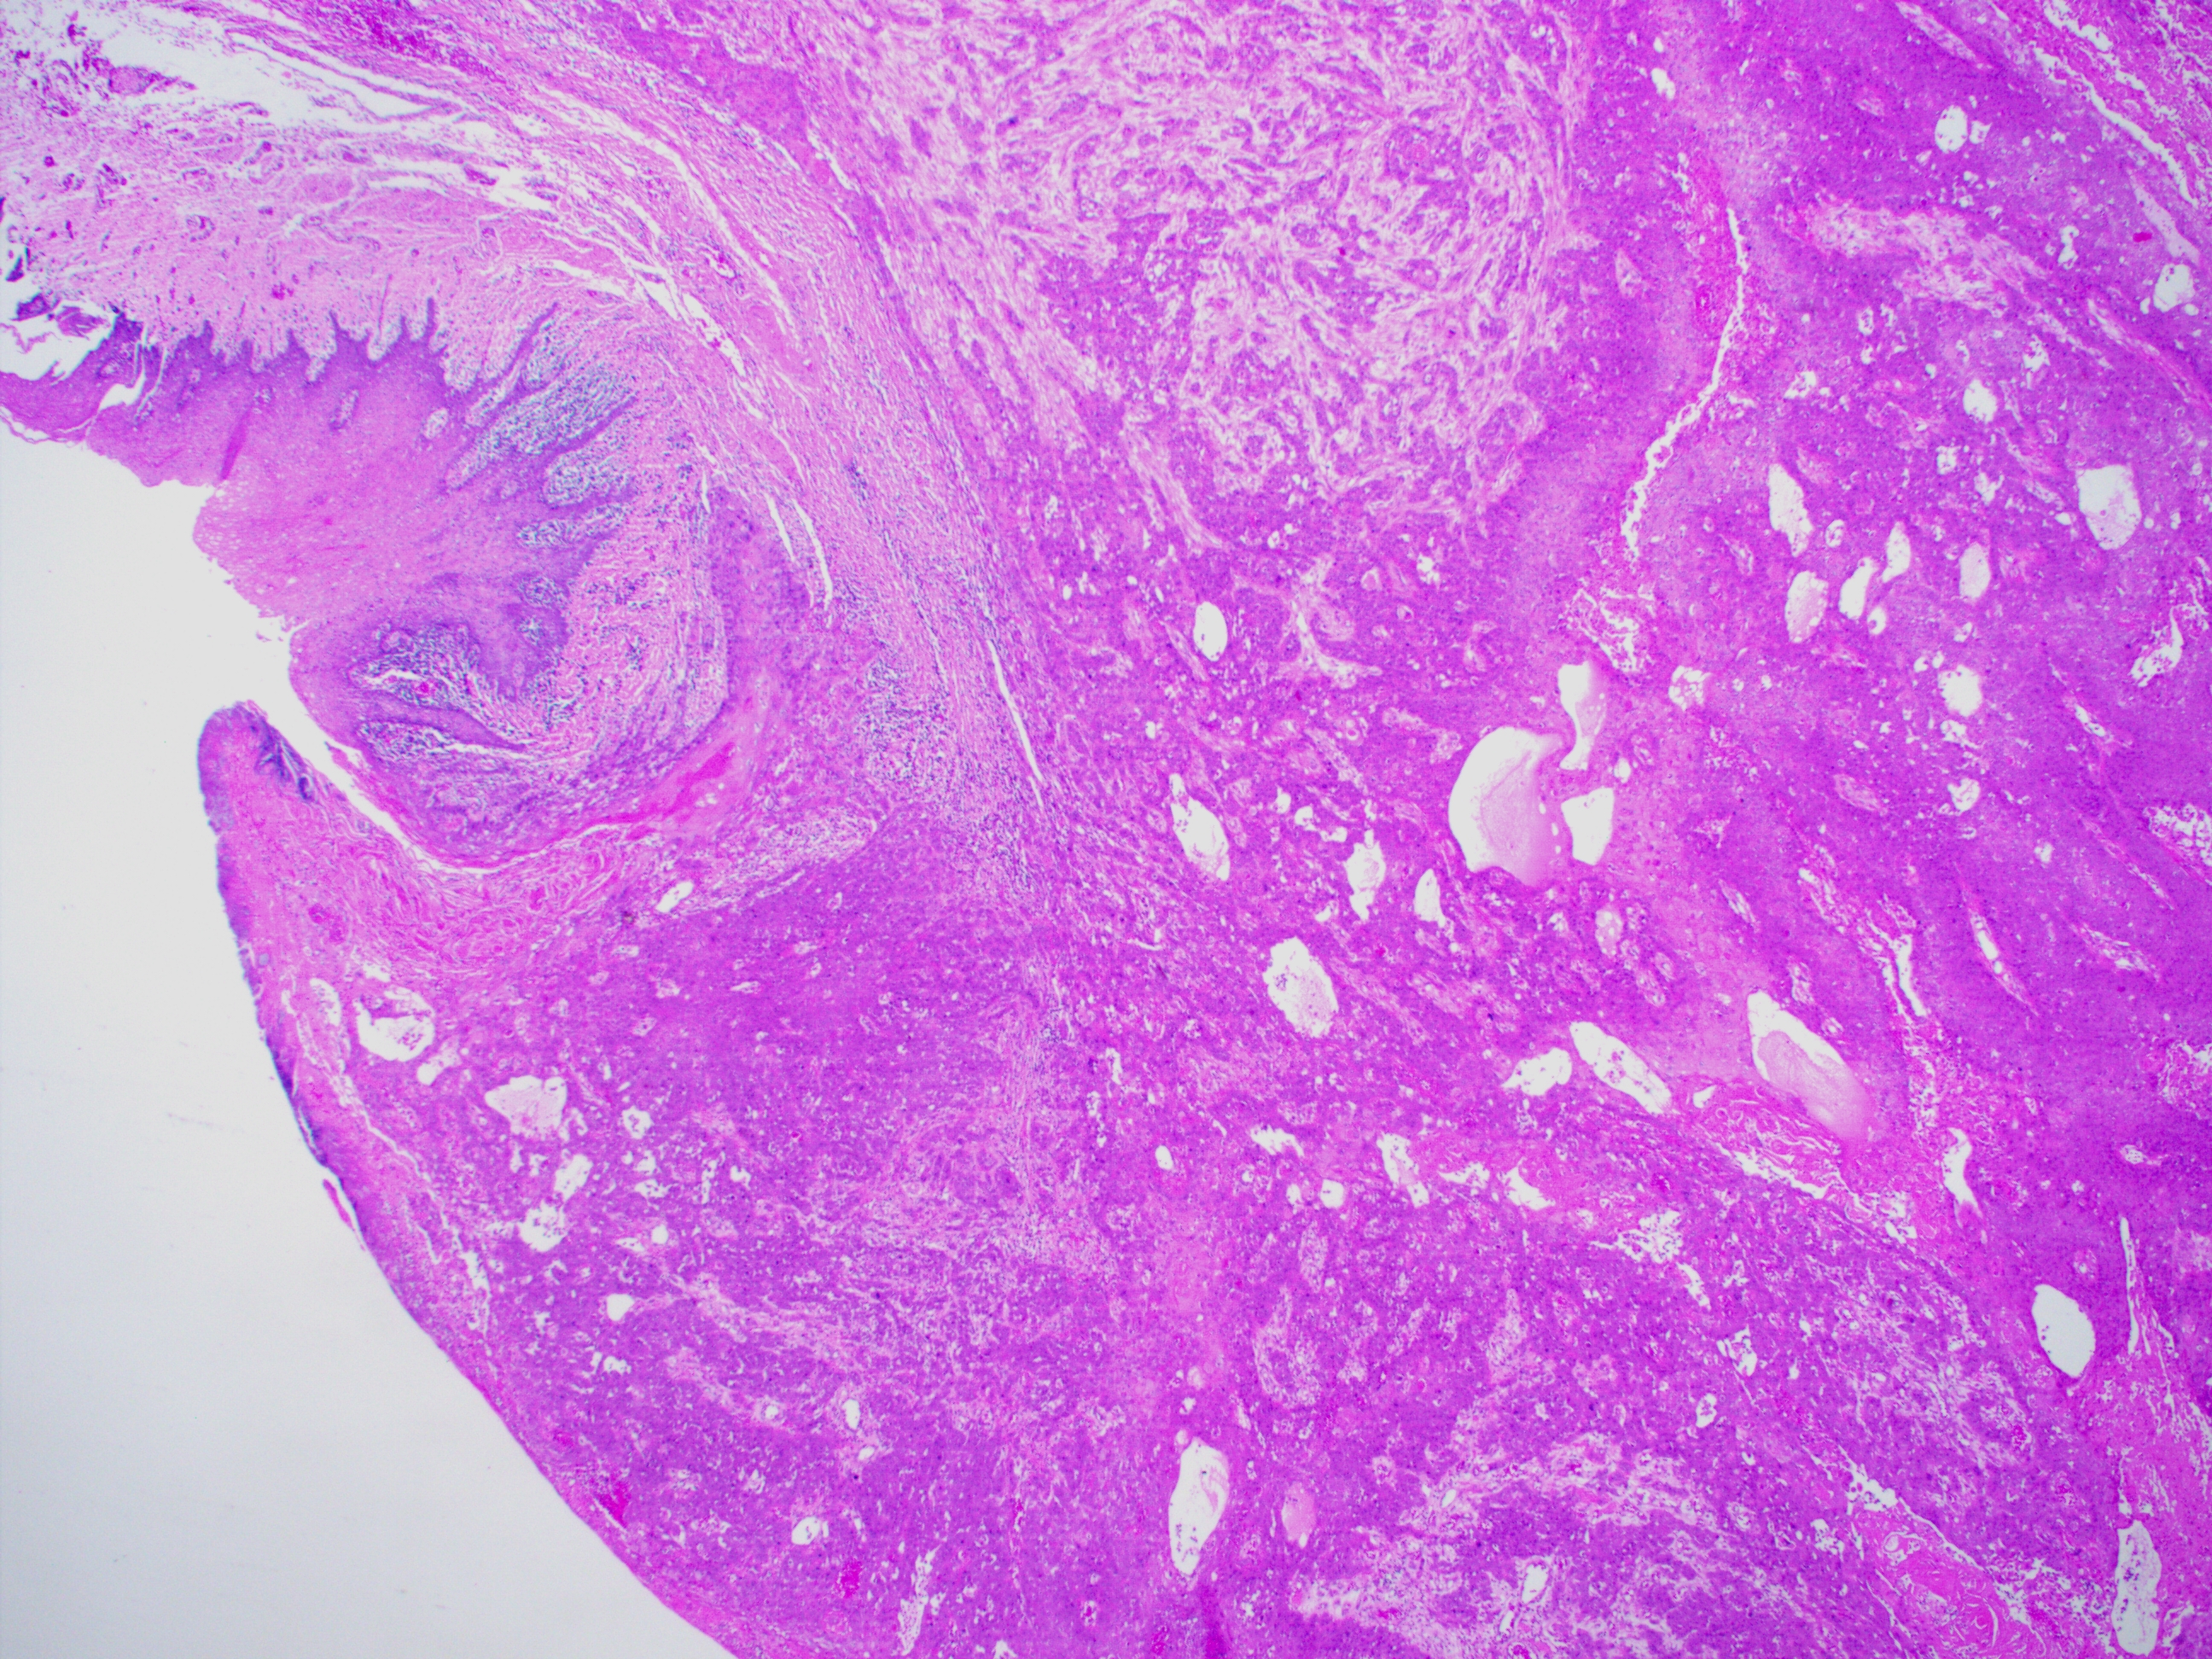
Figure 1. H&E, ×20.
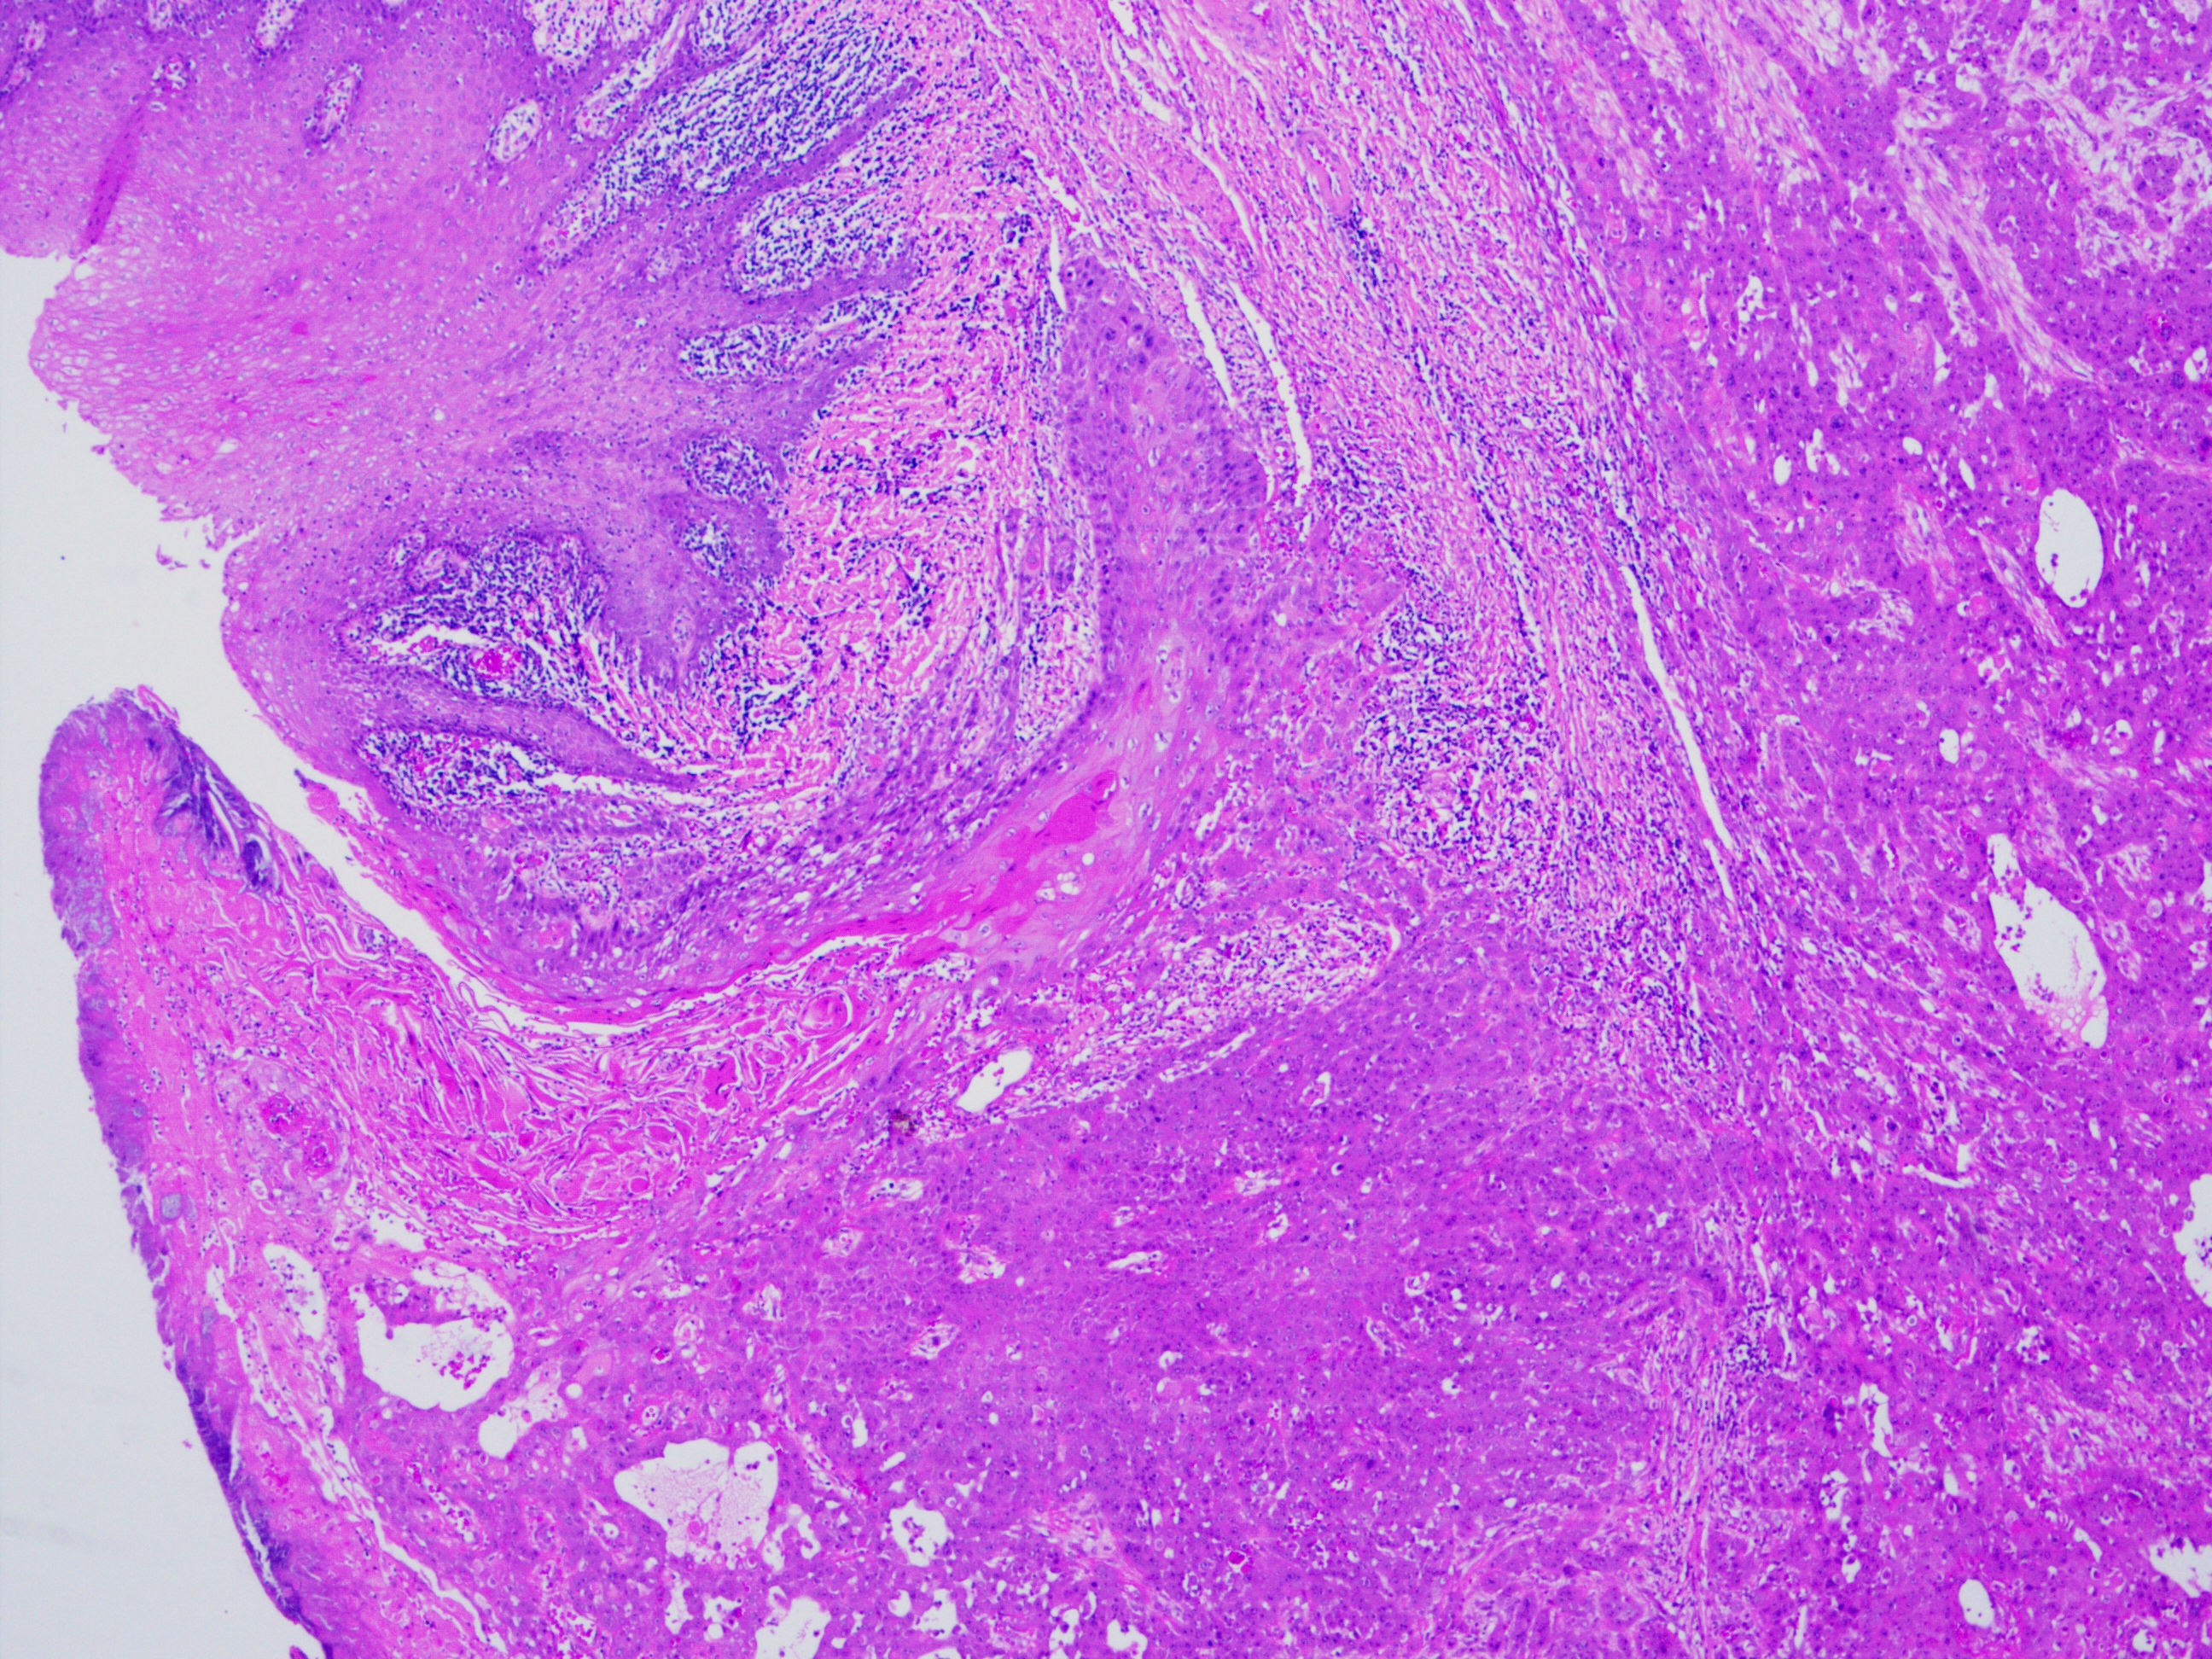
Figure 2. H&E, ×40.
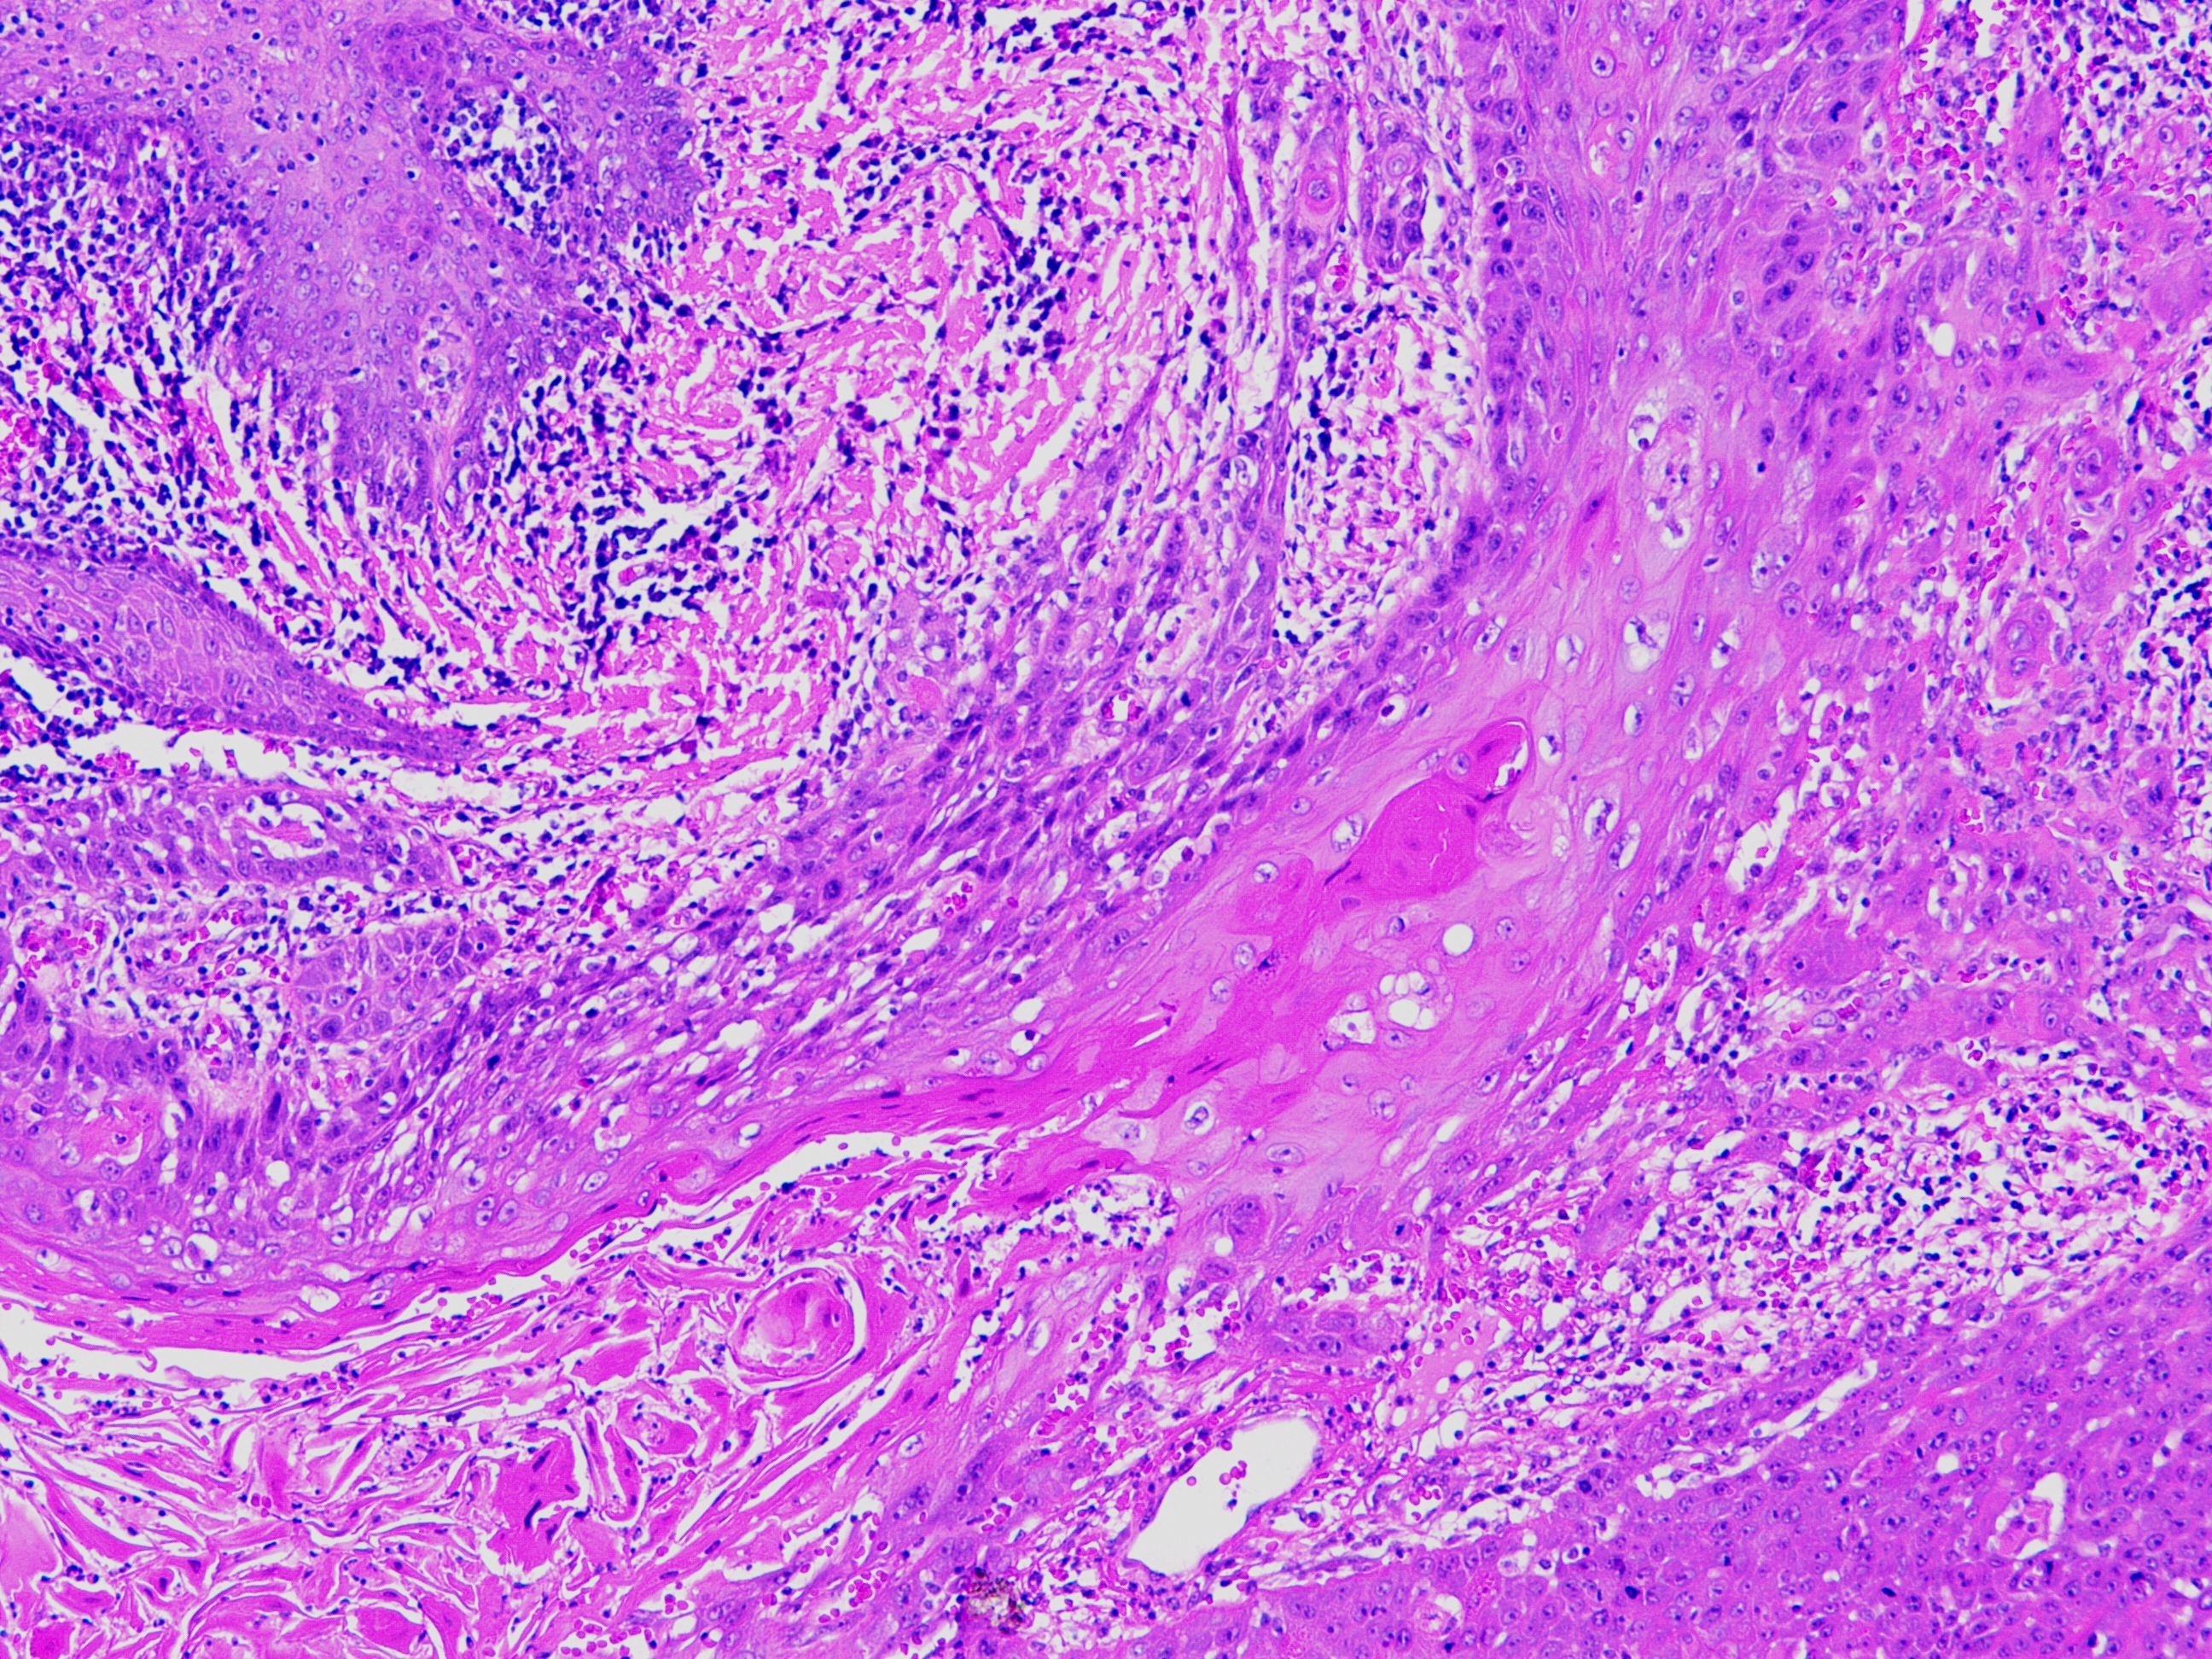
Figure 3. H&E, ×100.
Paraffin section from the gingiva or jaw, H&E: three microscope photos from the tumor.
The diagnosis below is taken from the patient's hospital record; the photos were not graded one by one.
{"diagnosis": "oral squamous cell carcinoma", "differentiation": "moderately differentiated"}